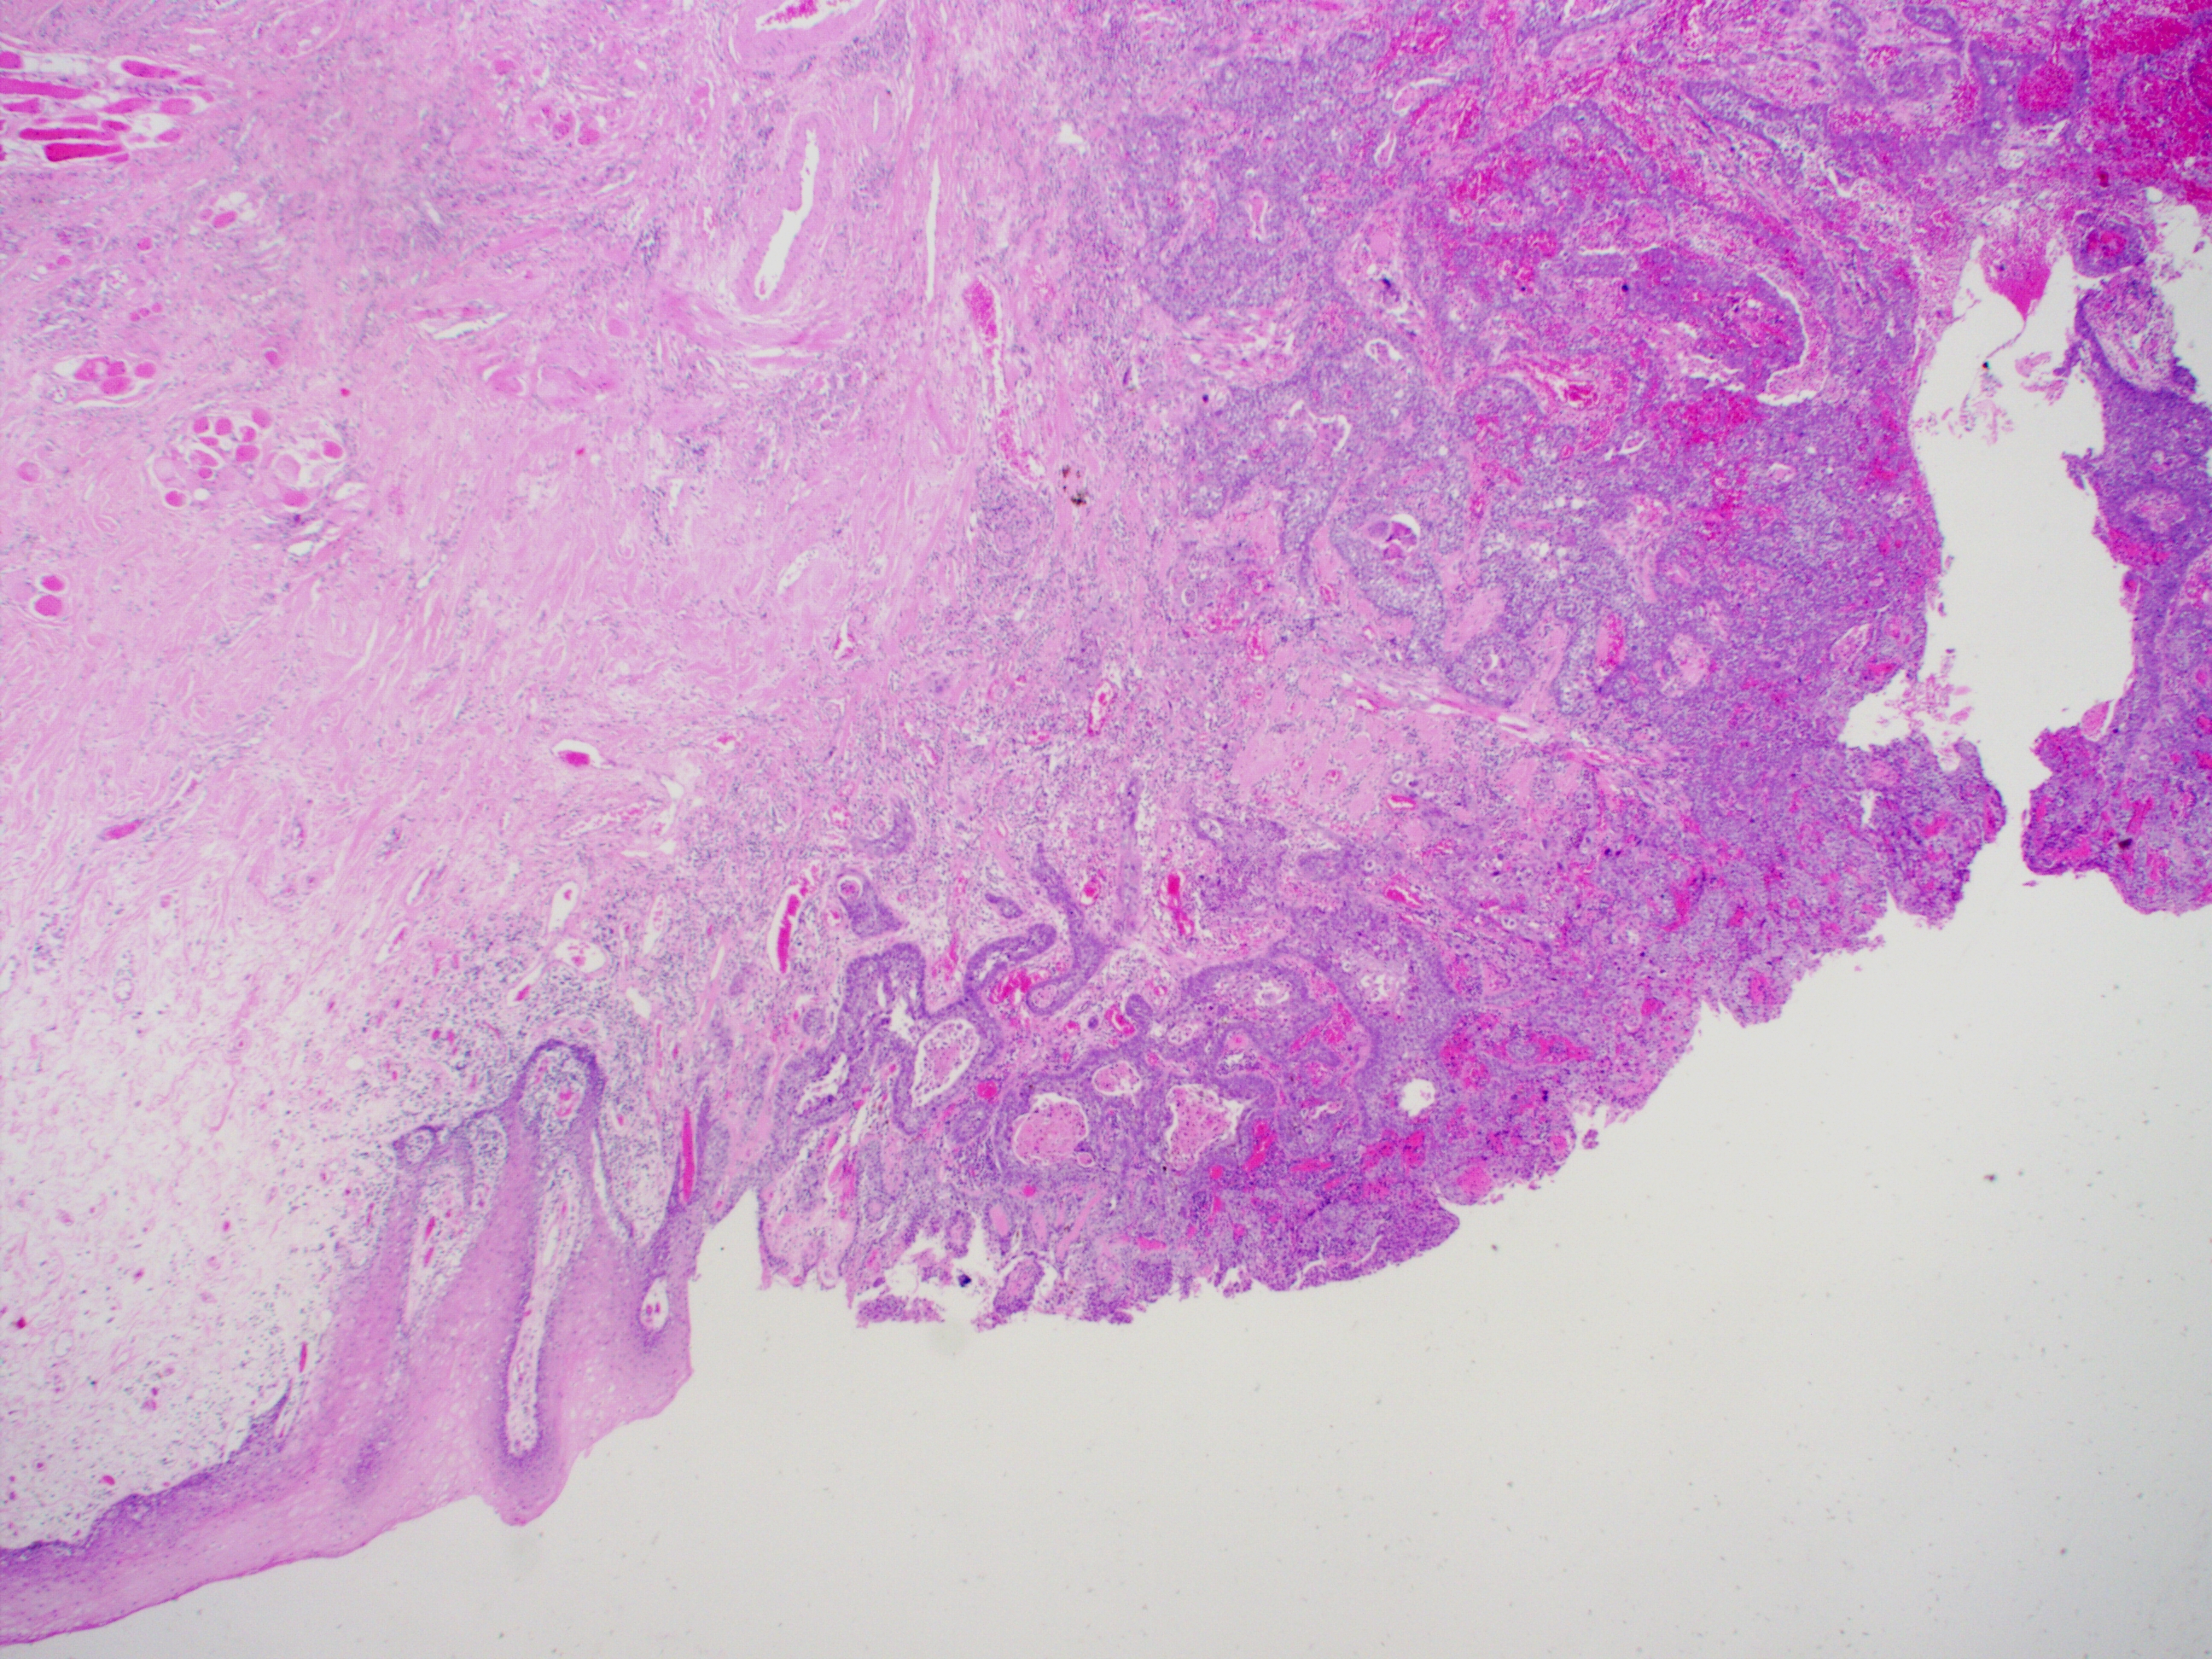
Image 1: H&E stain, 2x objective.
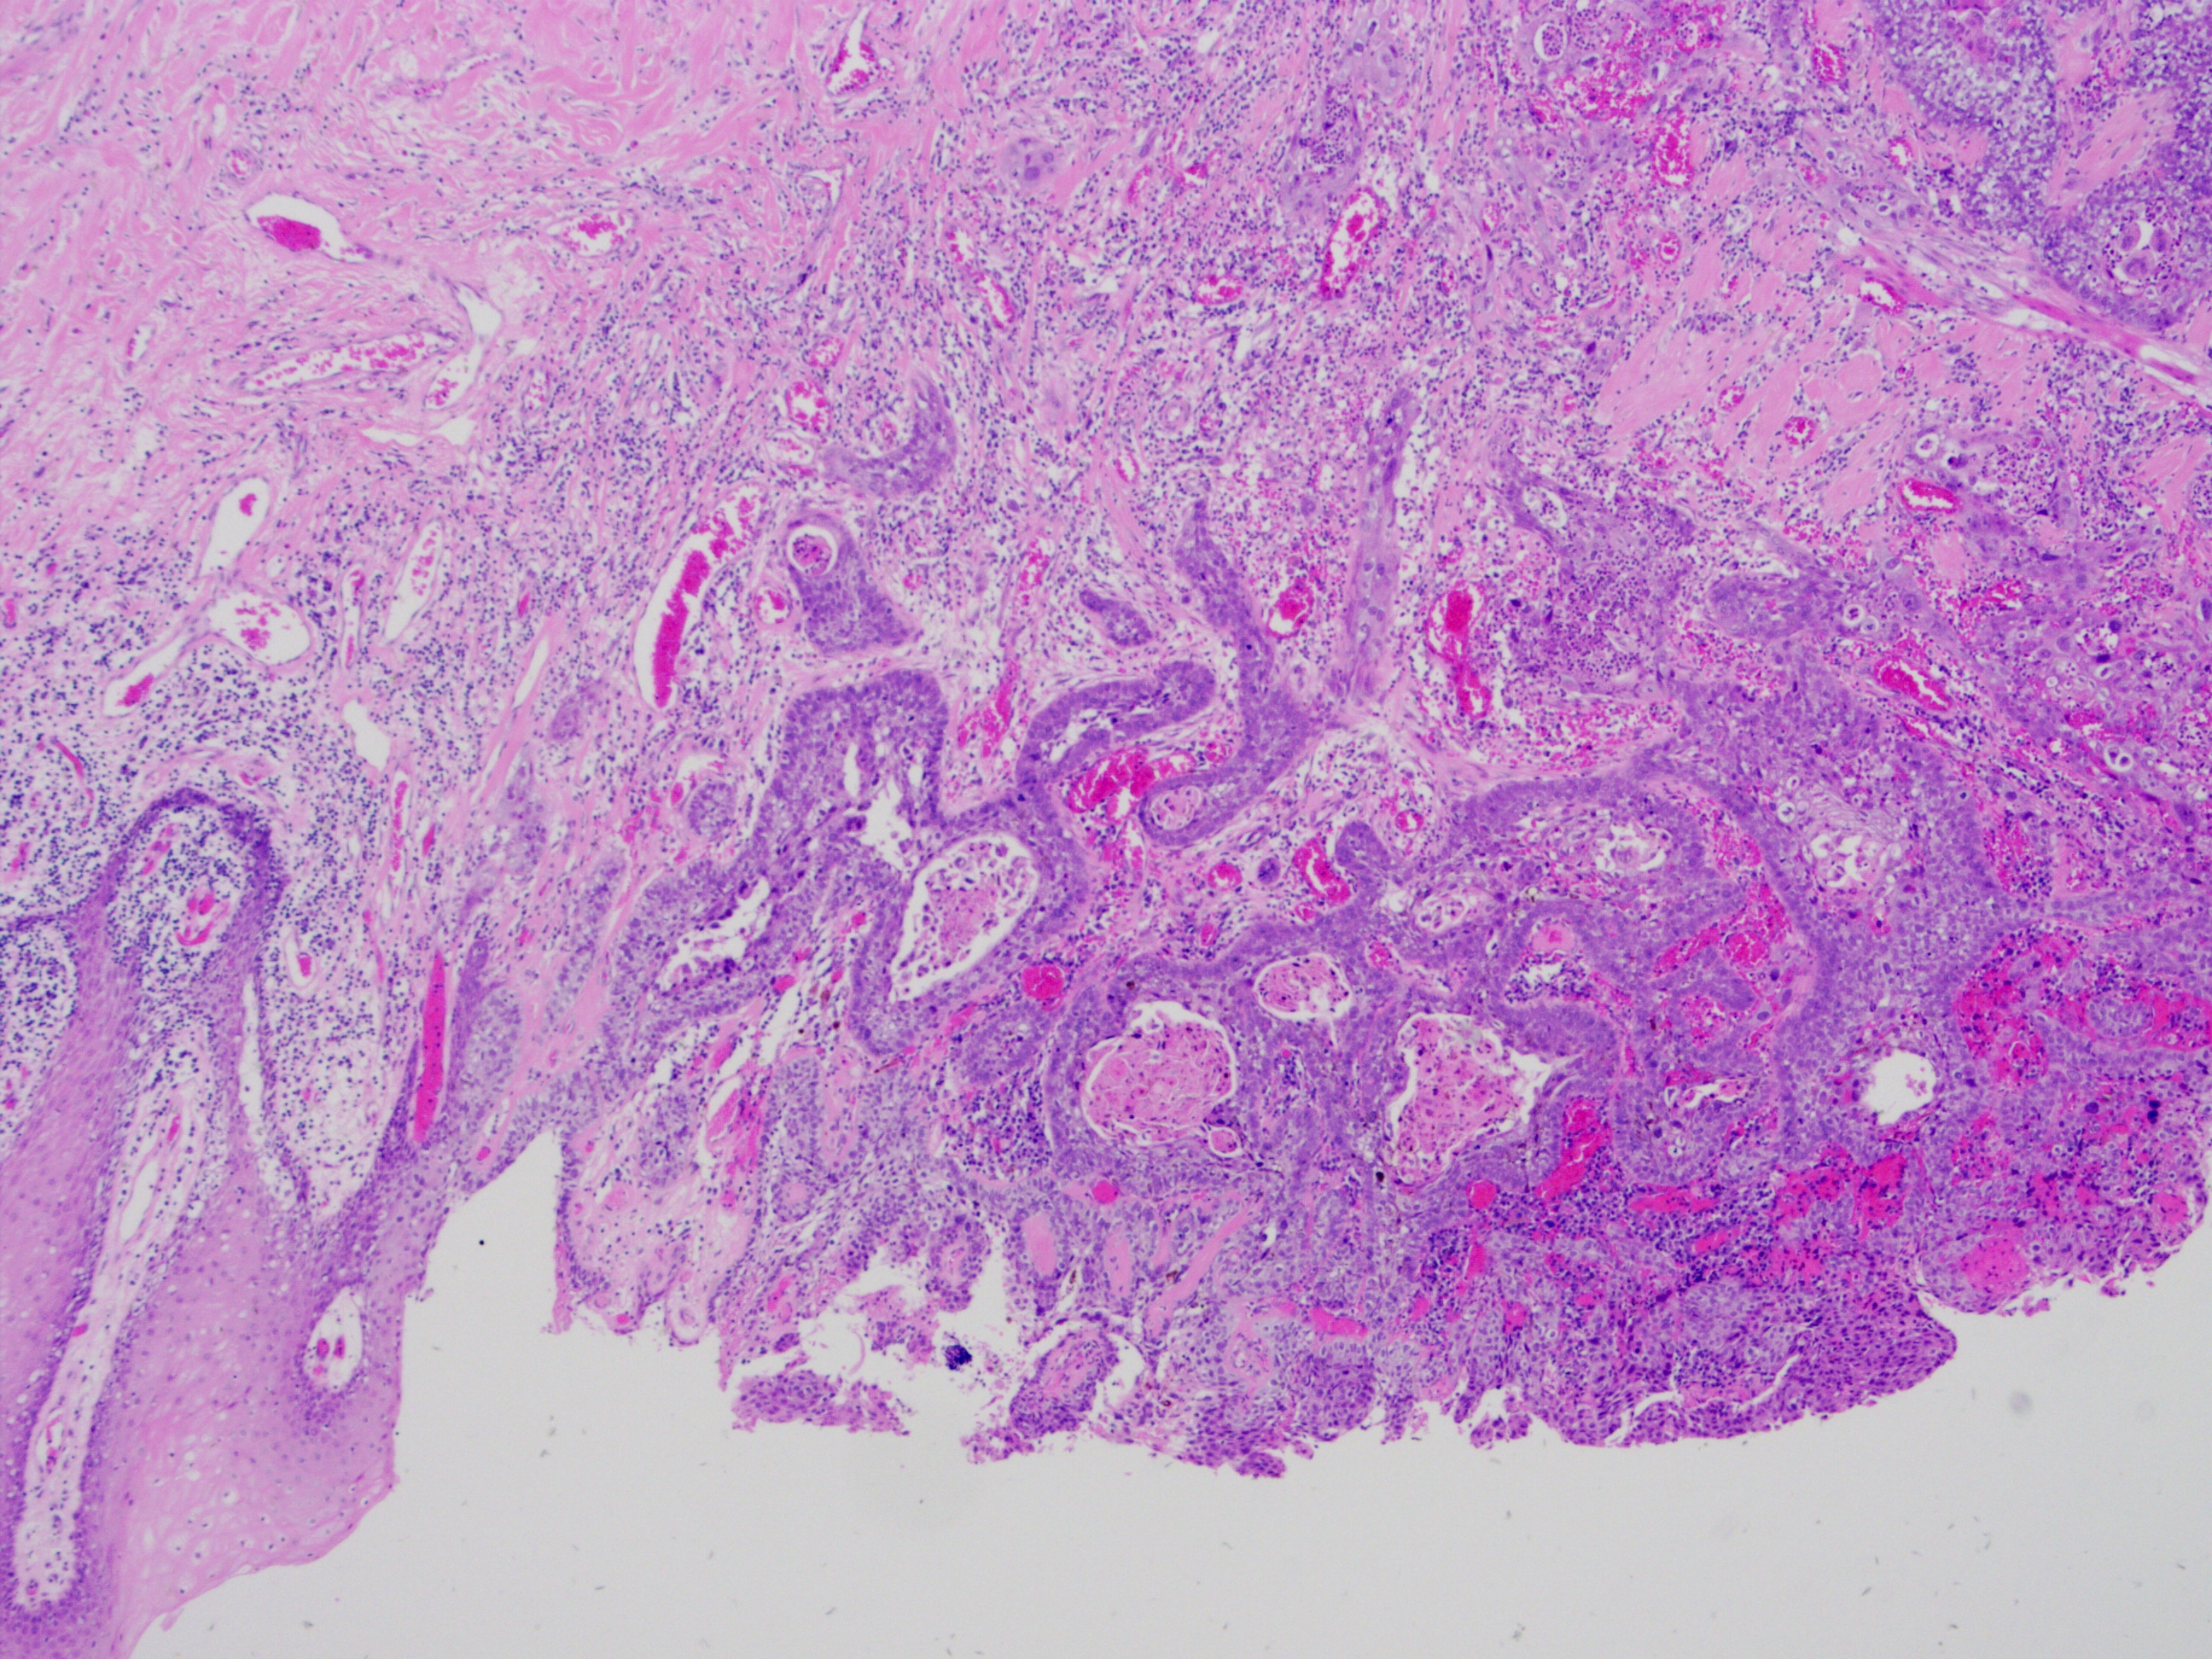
Image 2: H&E stain, 4x objective.
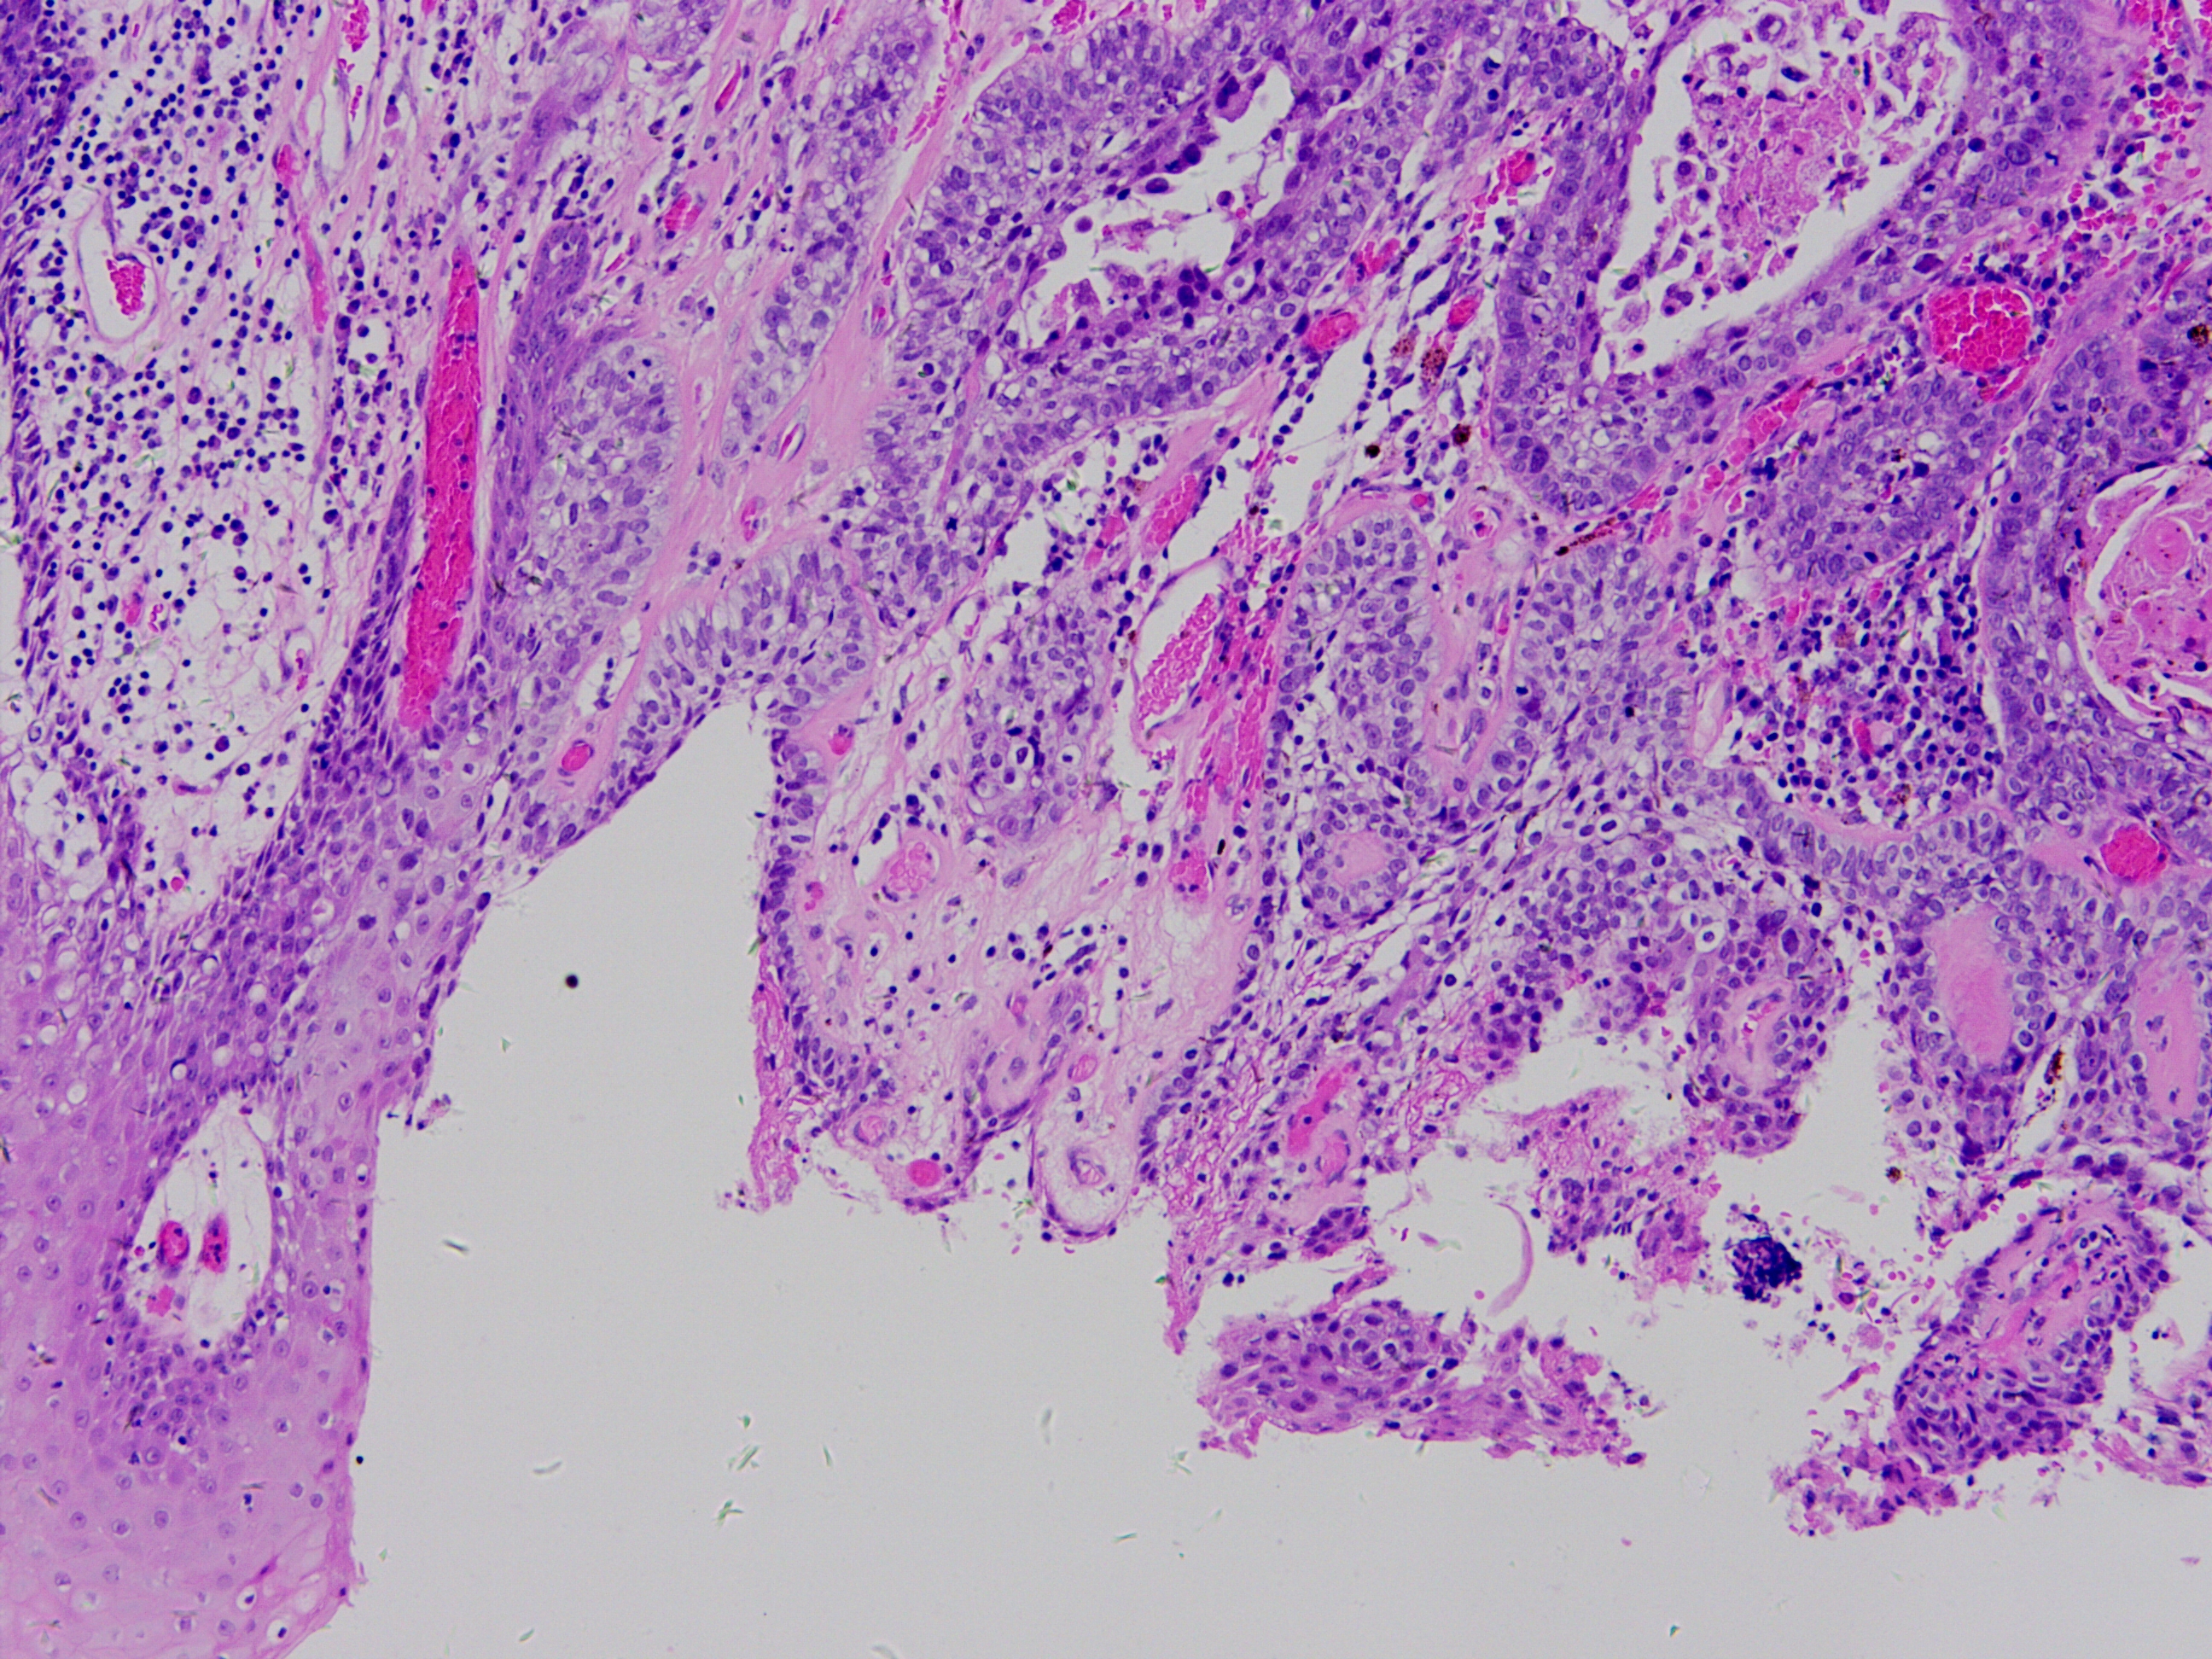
Image 3: H&E stain, 10x objective.
H&E-stained tissue from a patient who had surgery for a lesion of the oropharynx or palate. The photos show the lesion.
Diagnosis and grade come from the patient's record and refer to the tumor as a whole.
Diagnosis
Squamous cell carcinoma, poorly differentiated.